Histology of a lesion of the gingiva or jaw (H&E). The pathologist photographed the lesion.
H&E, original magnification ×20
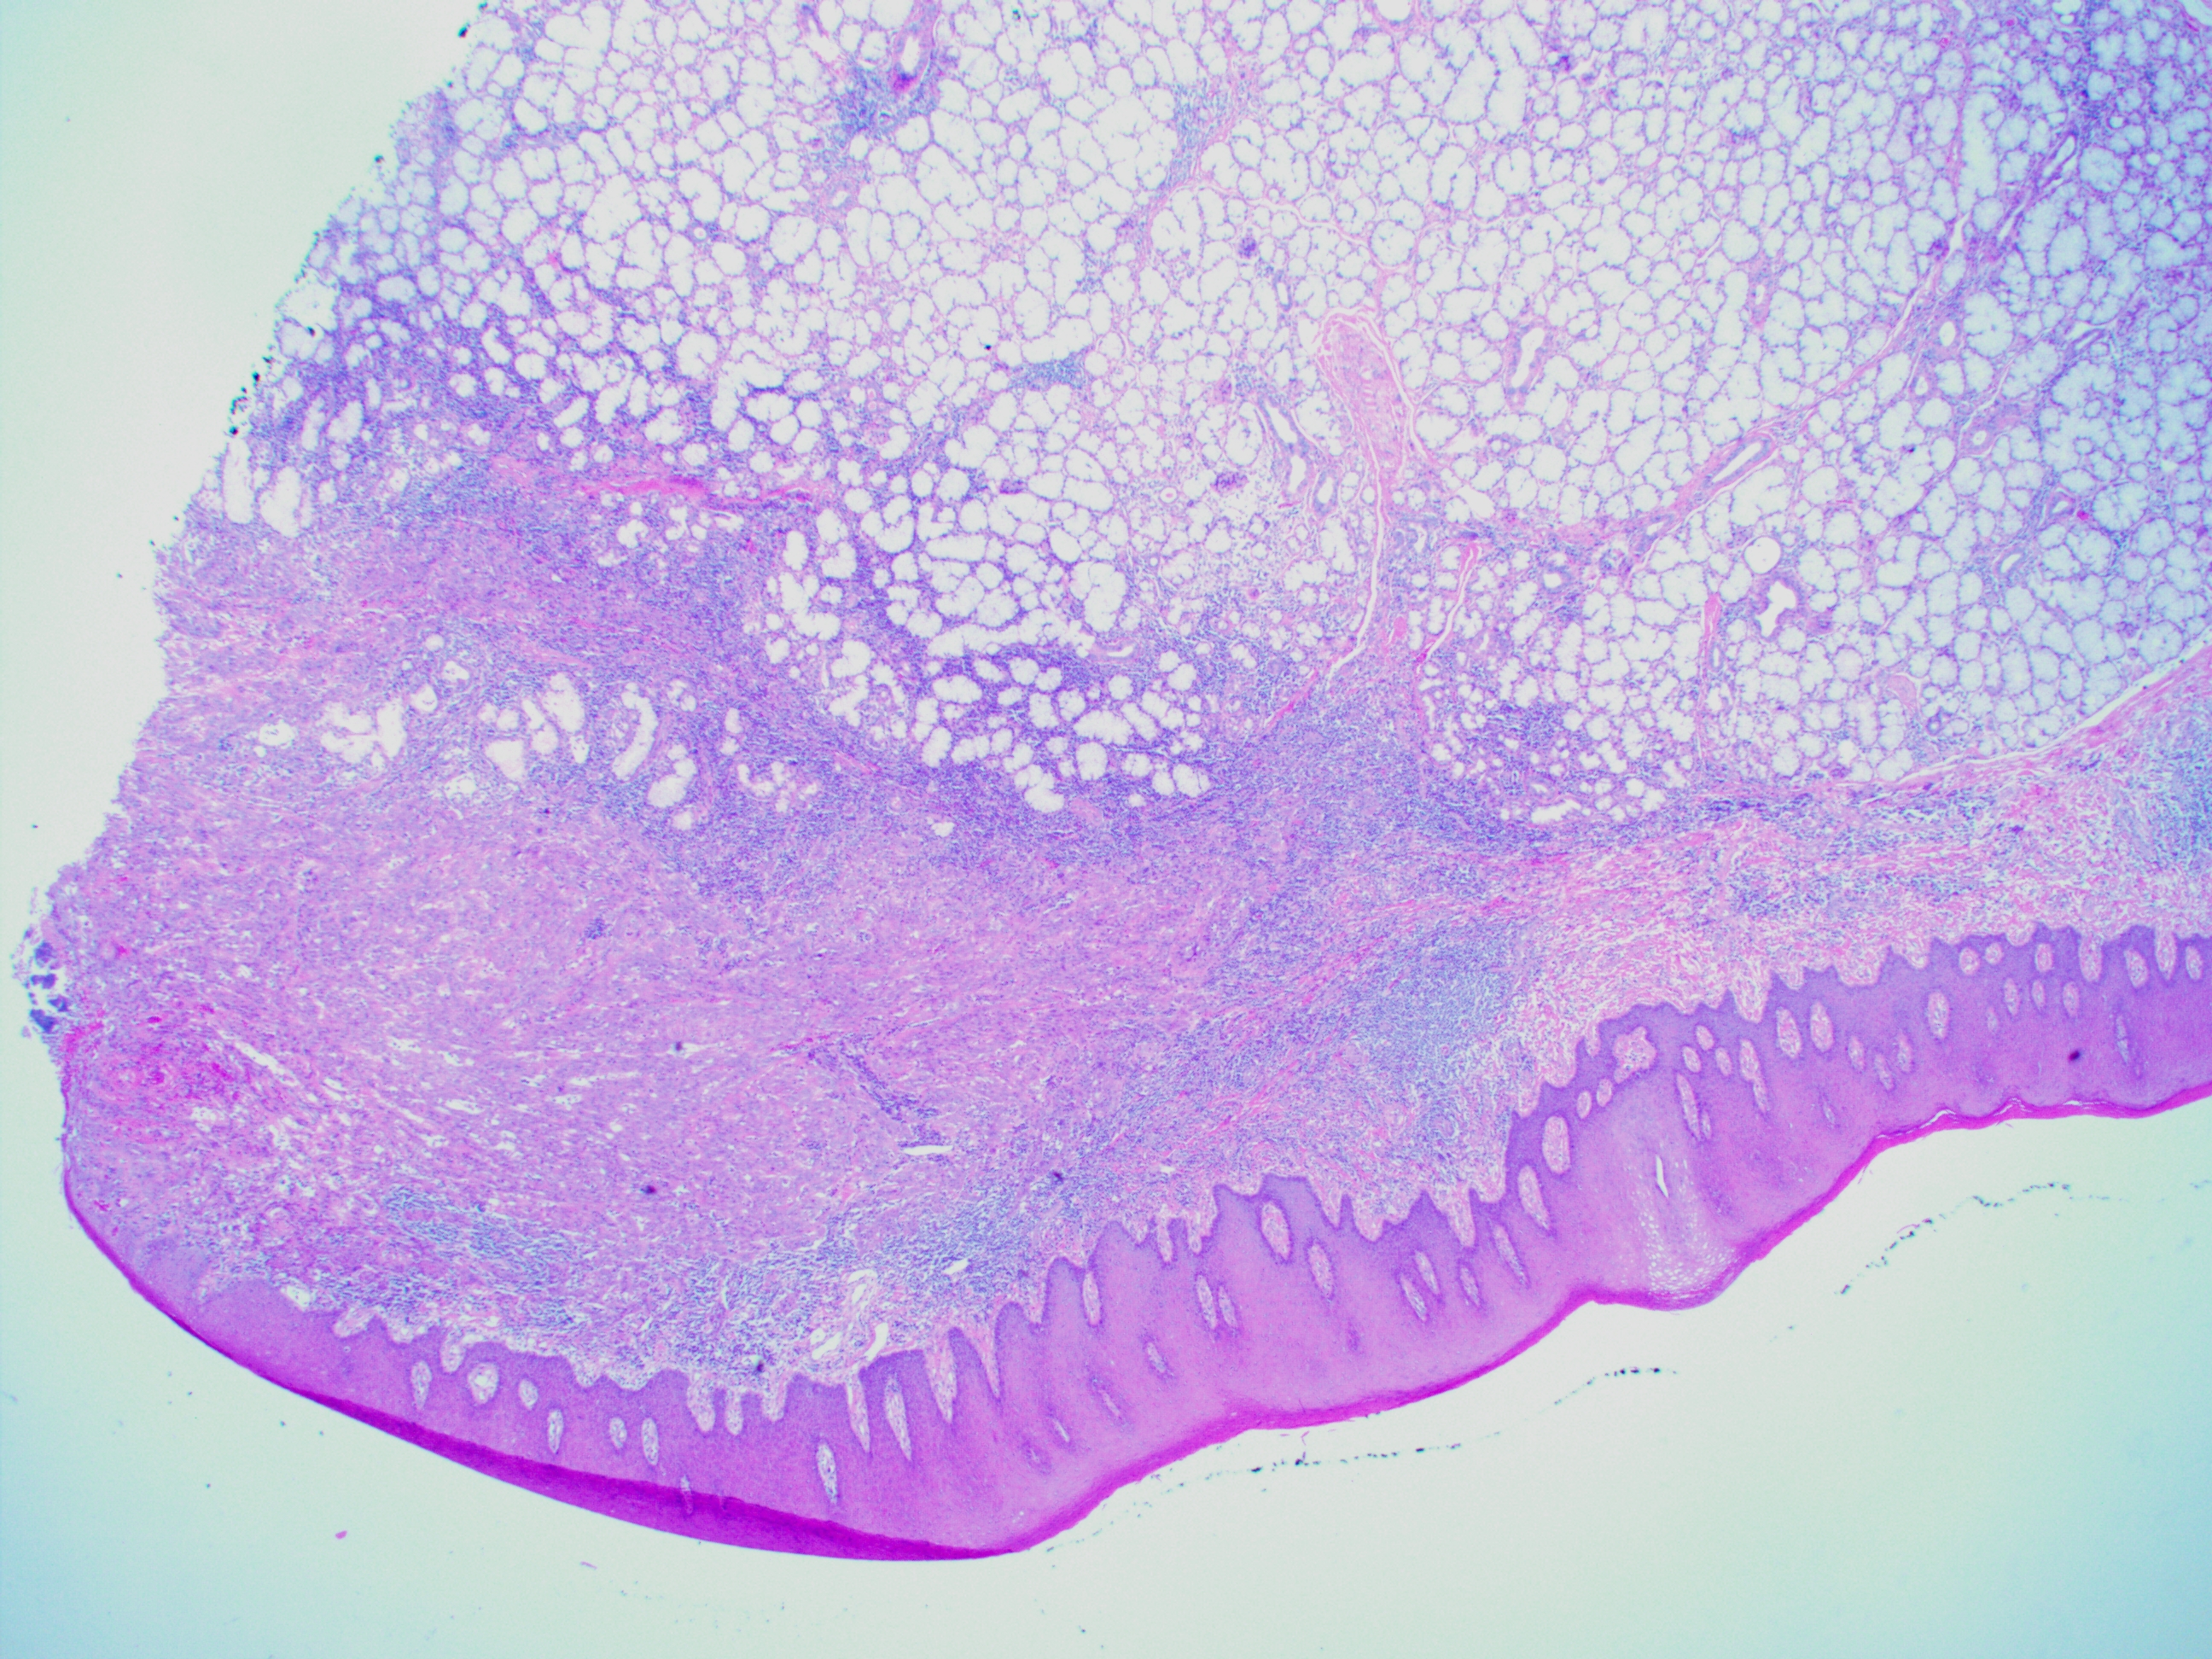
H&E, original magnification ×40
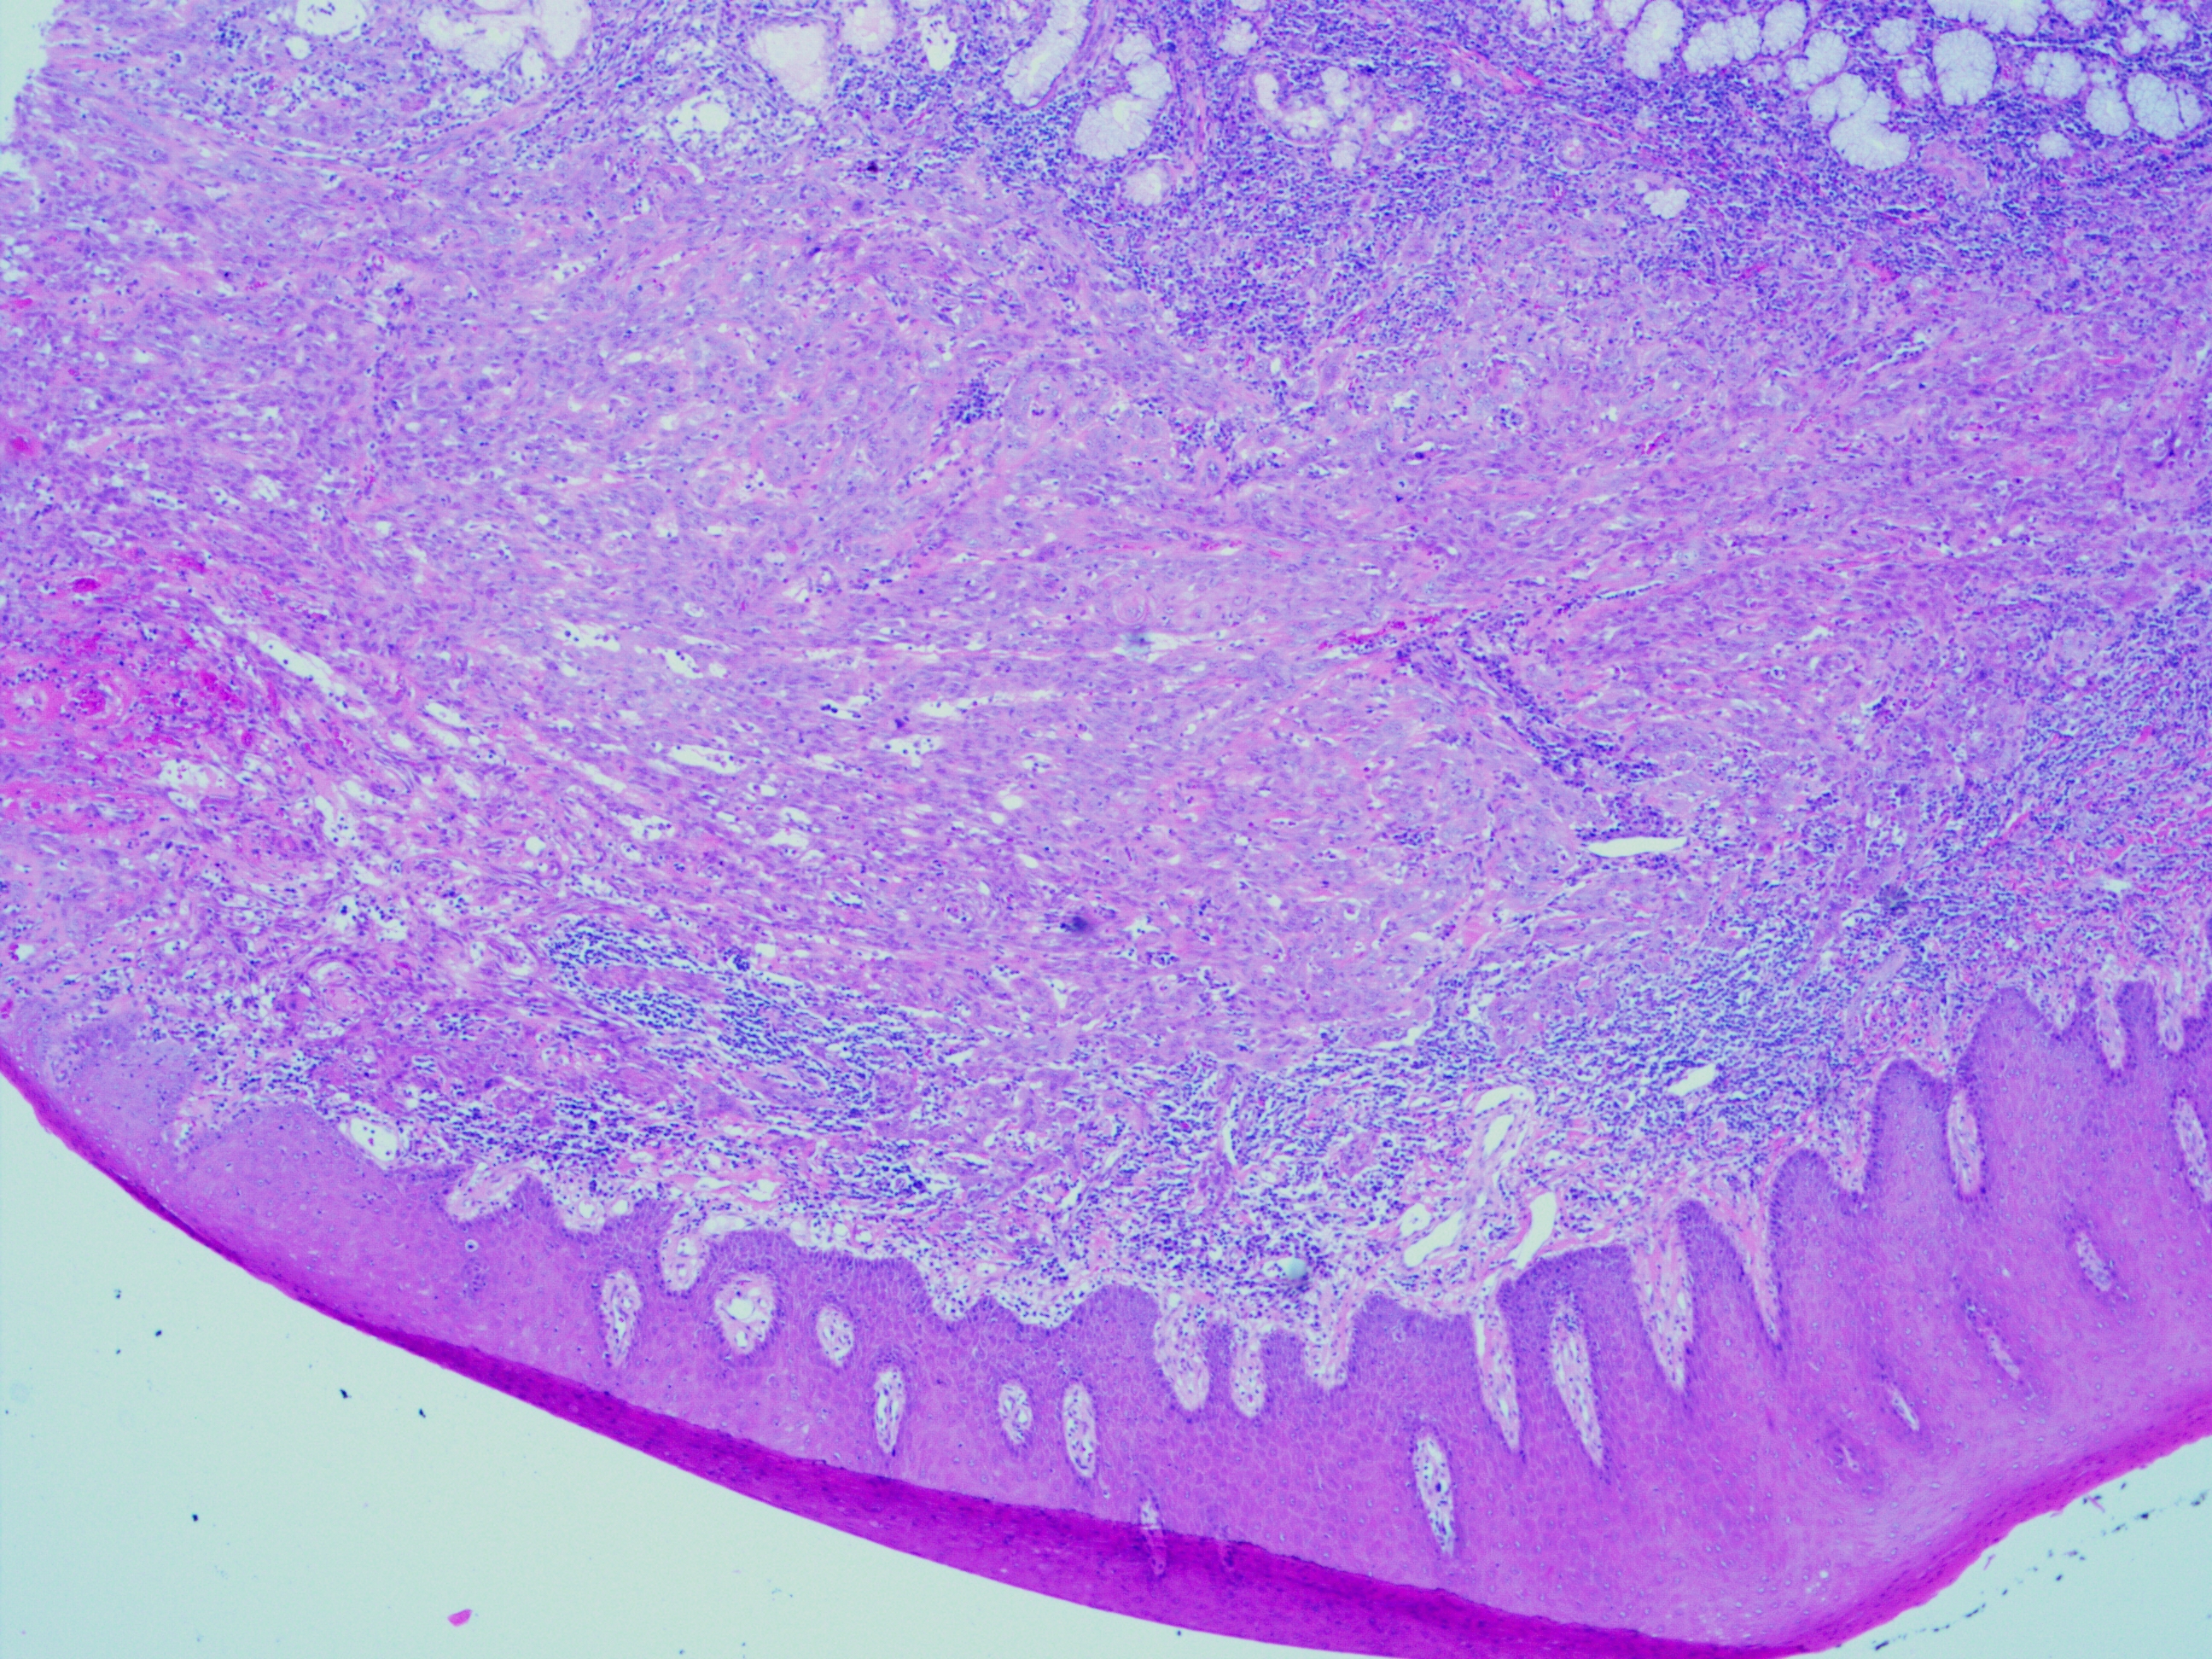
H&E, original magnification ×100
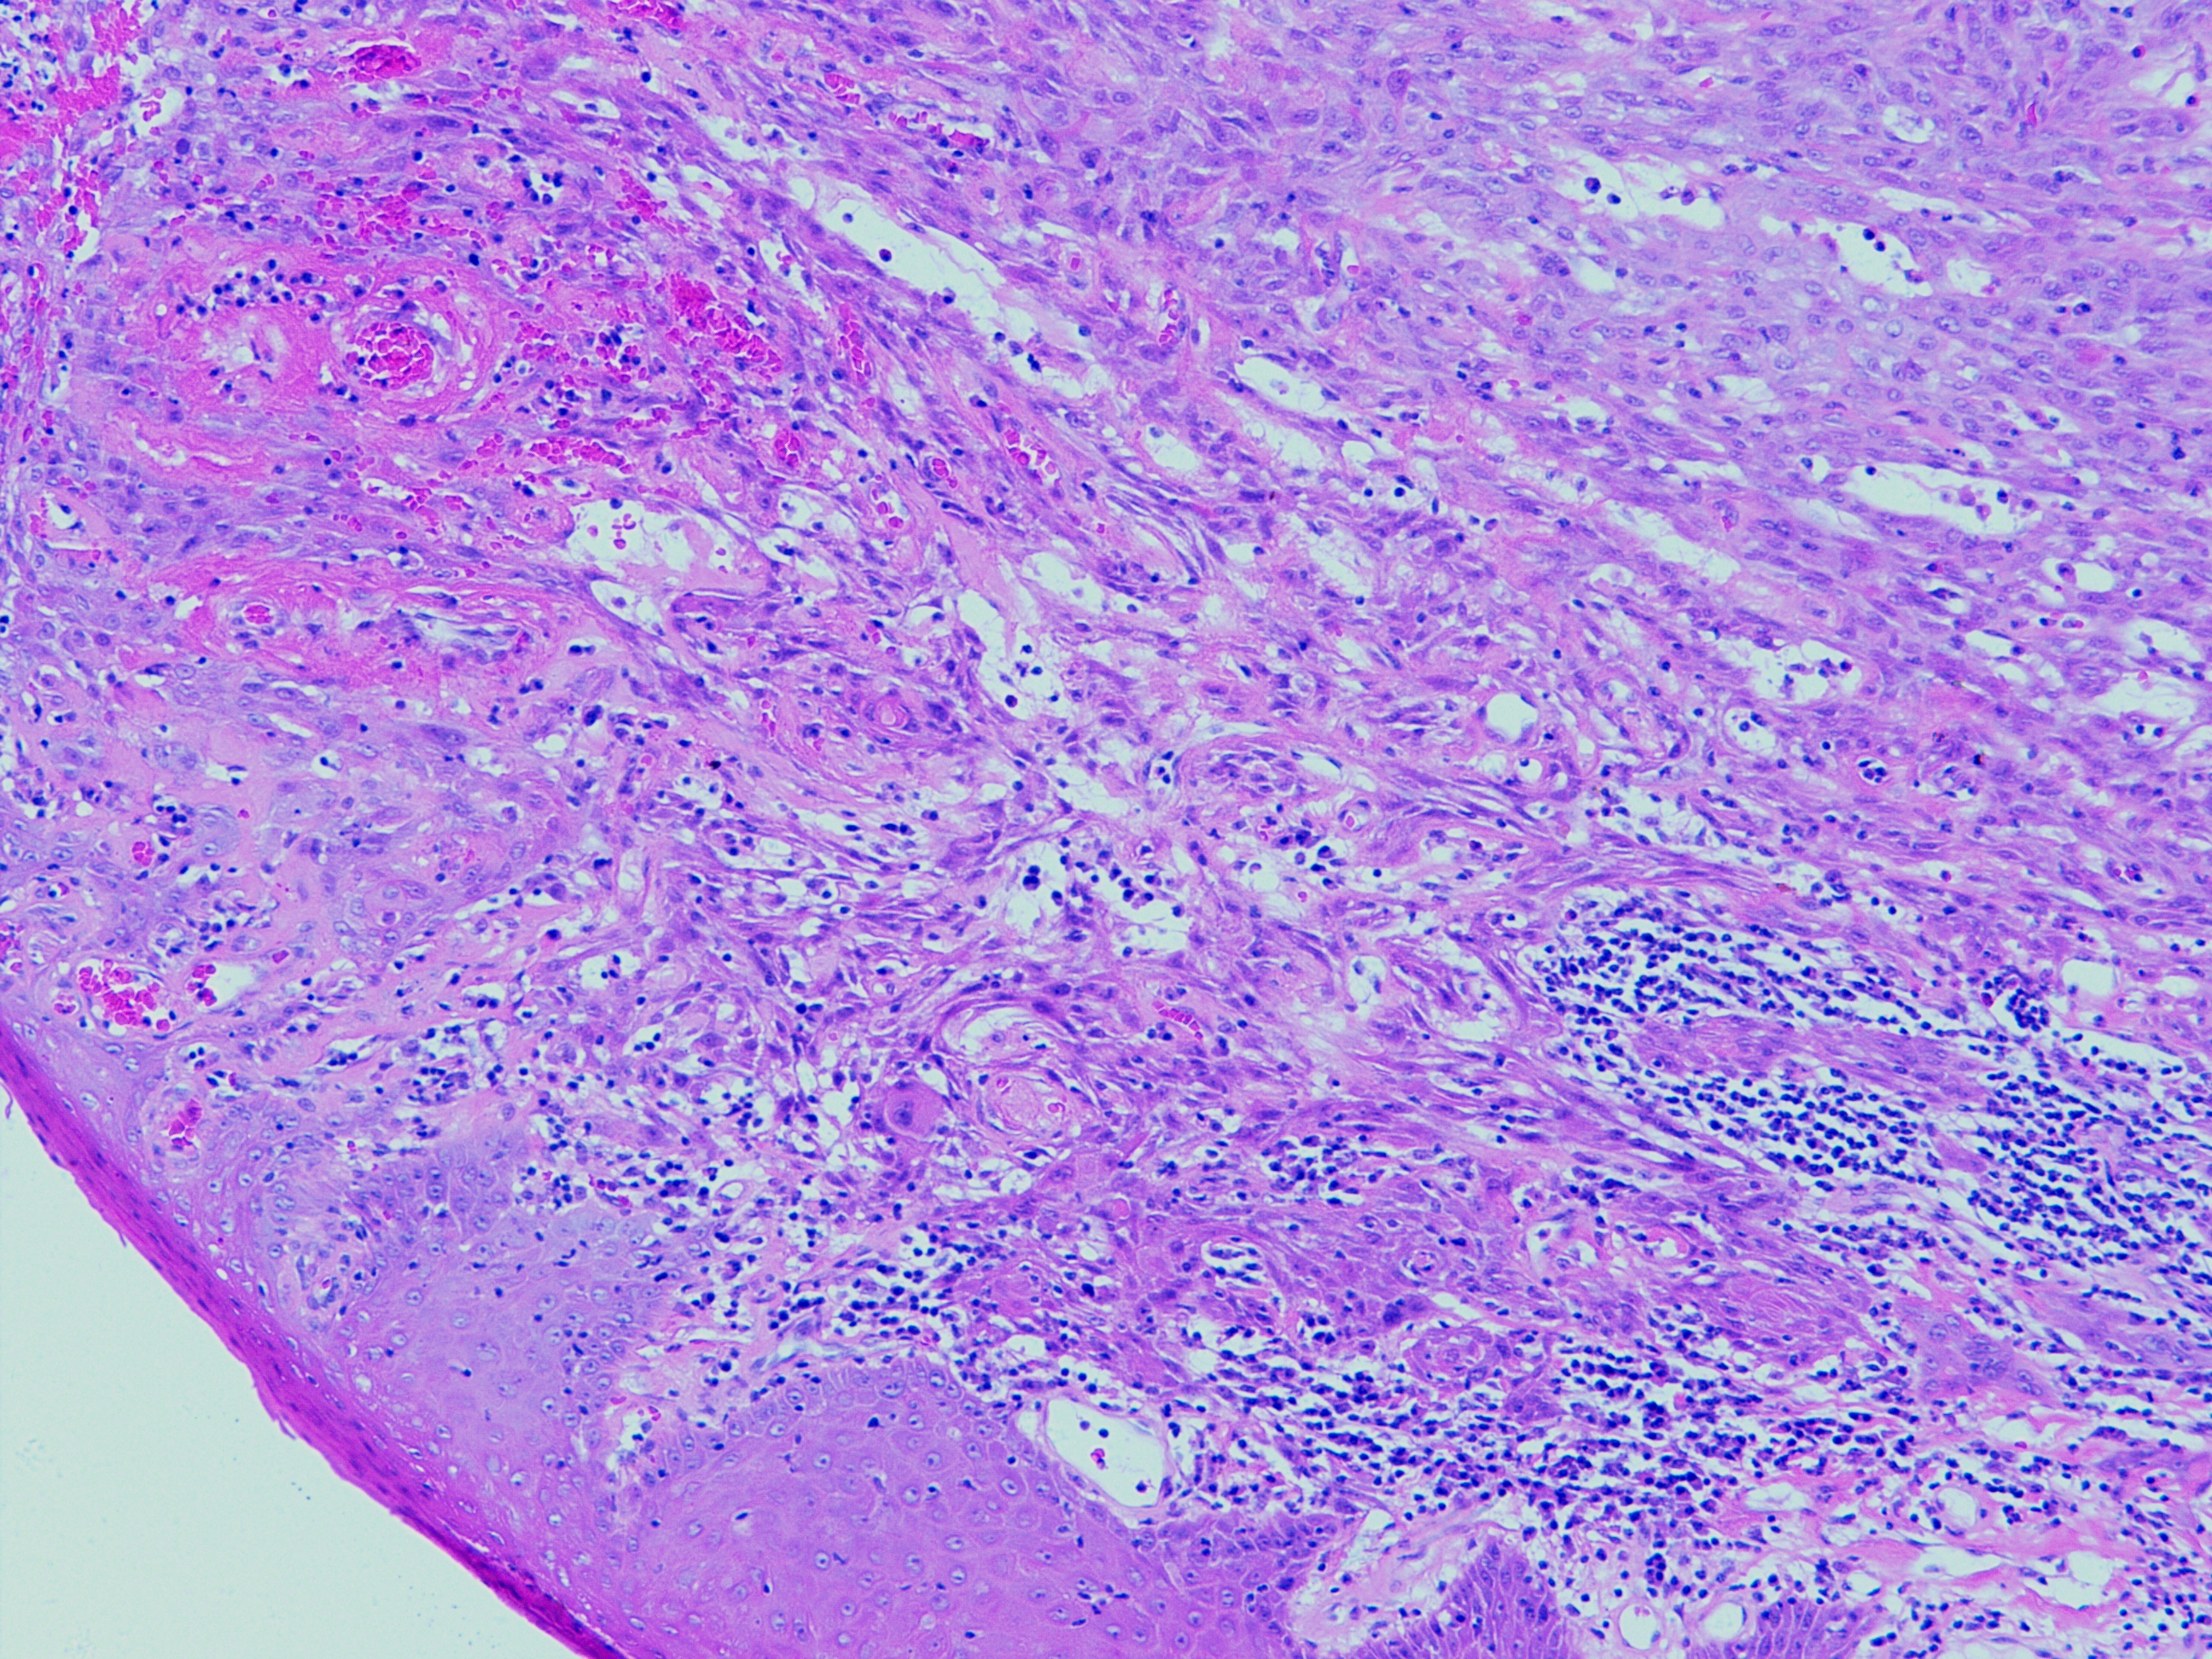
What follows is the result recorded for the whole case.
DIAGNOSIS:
Poorly differentiated oral squamous cell carcinoma.